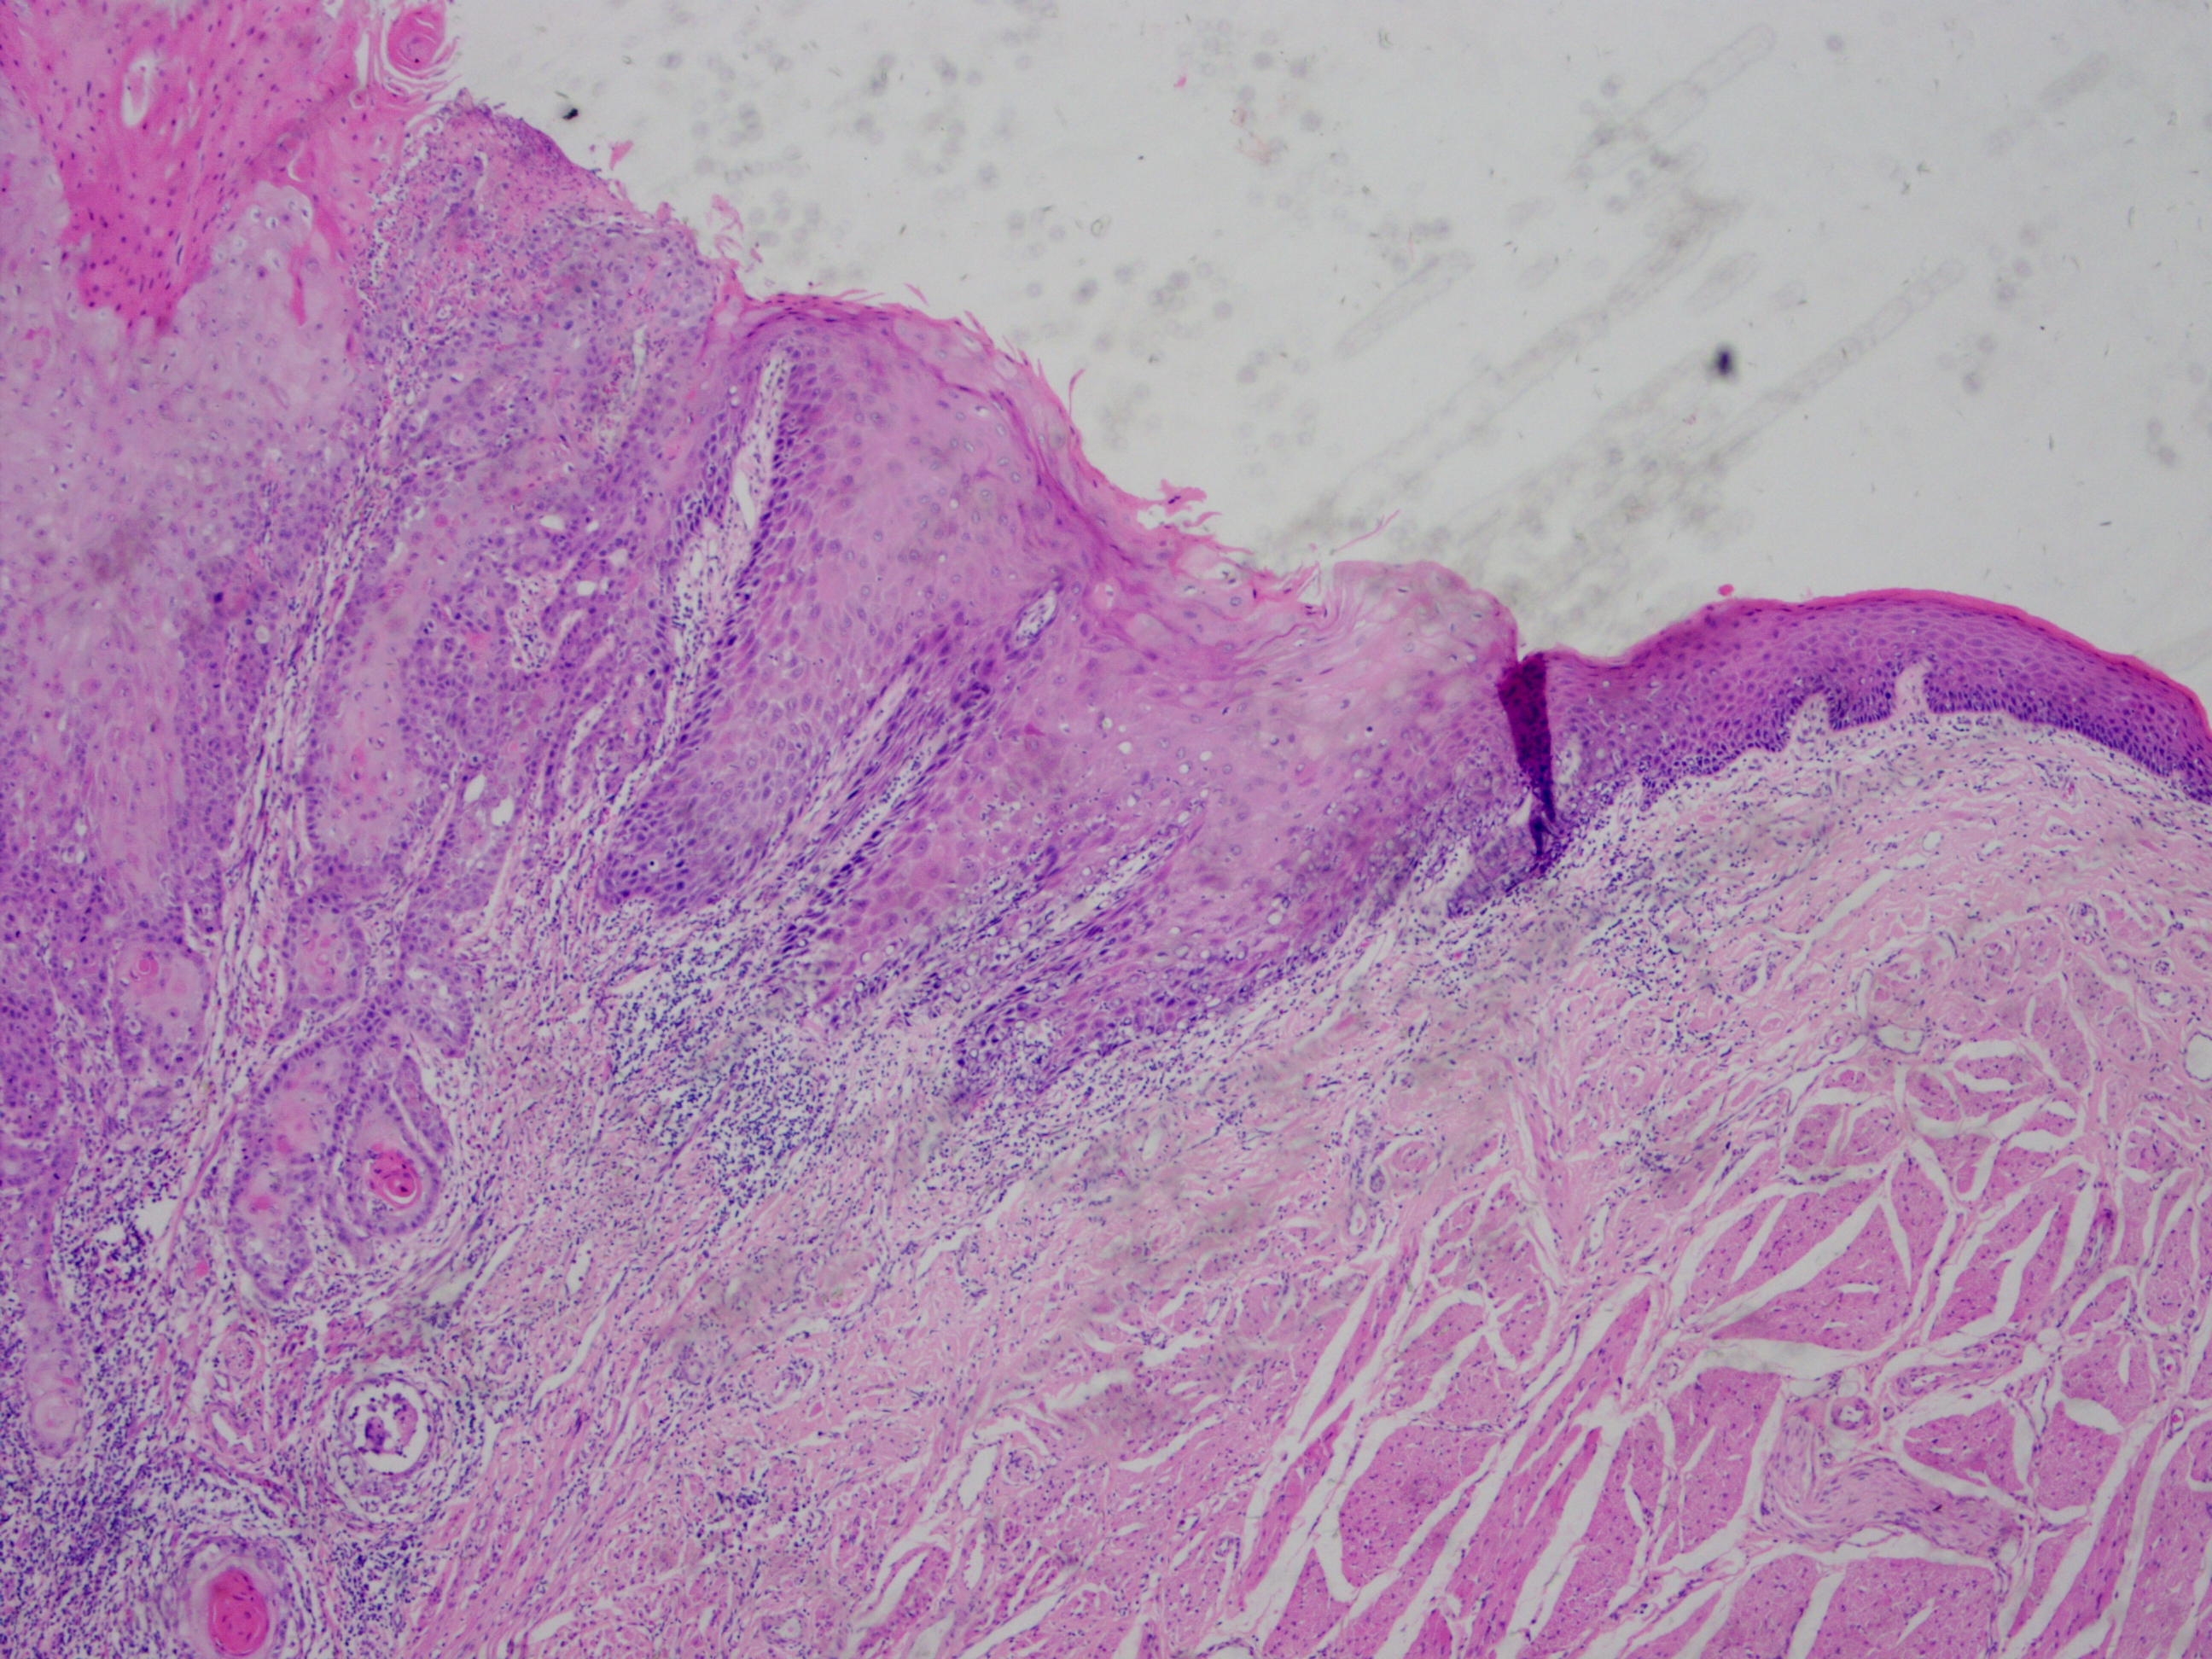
Above: total magnification 40×.
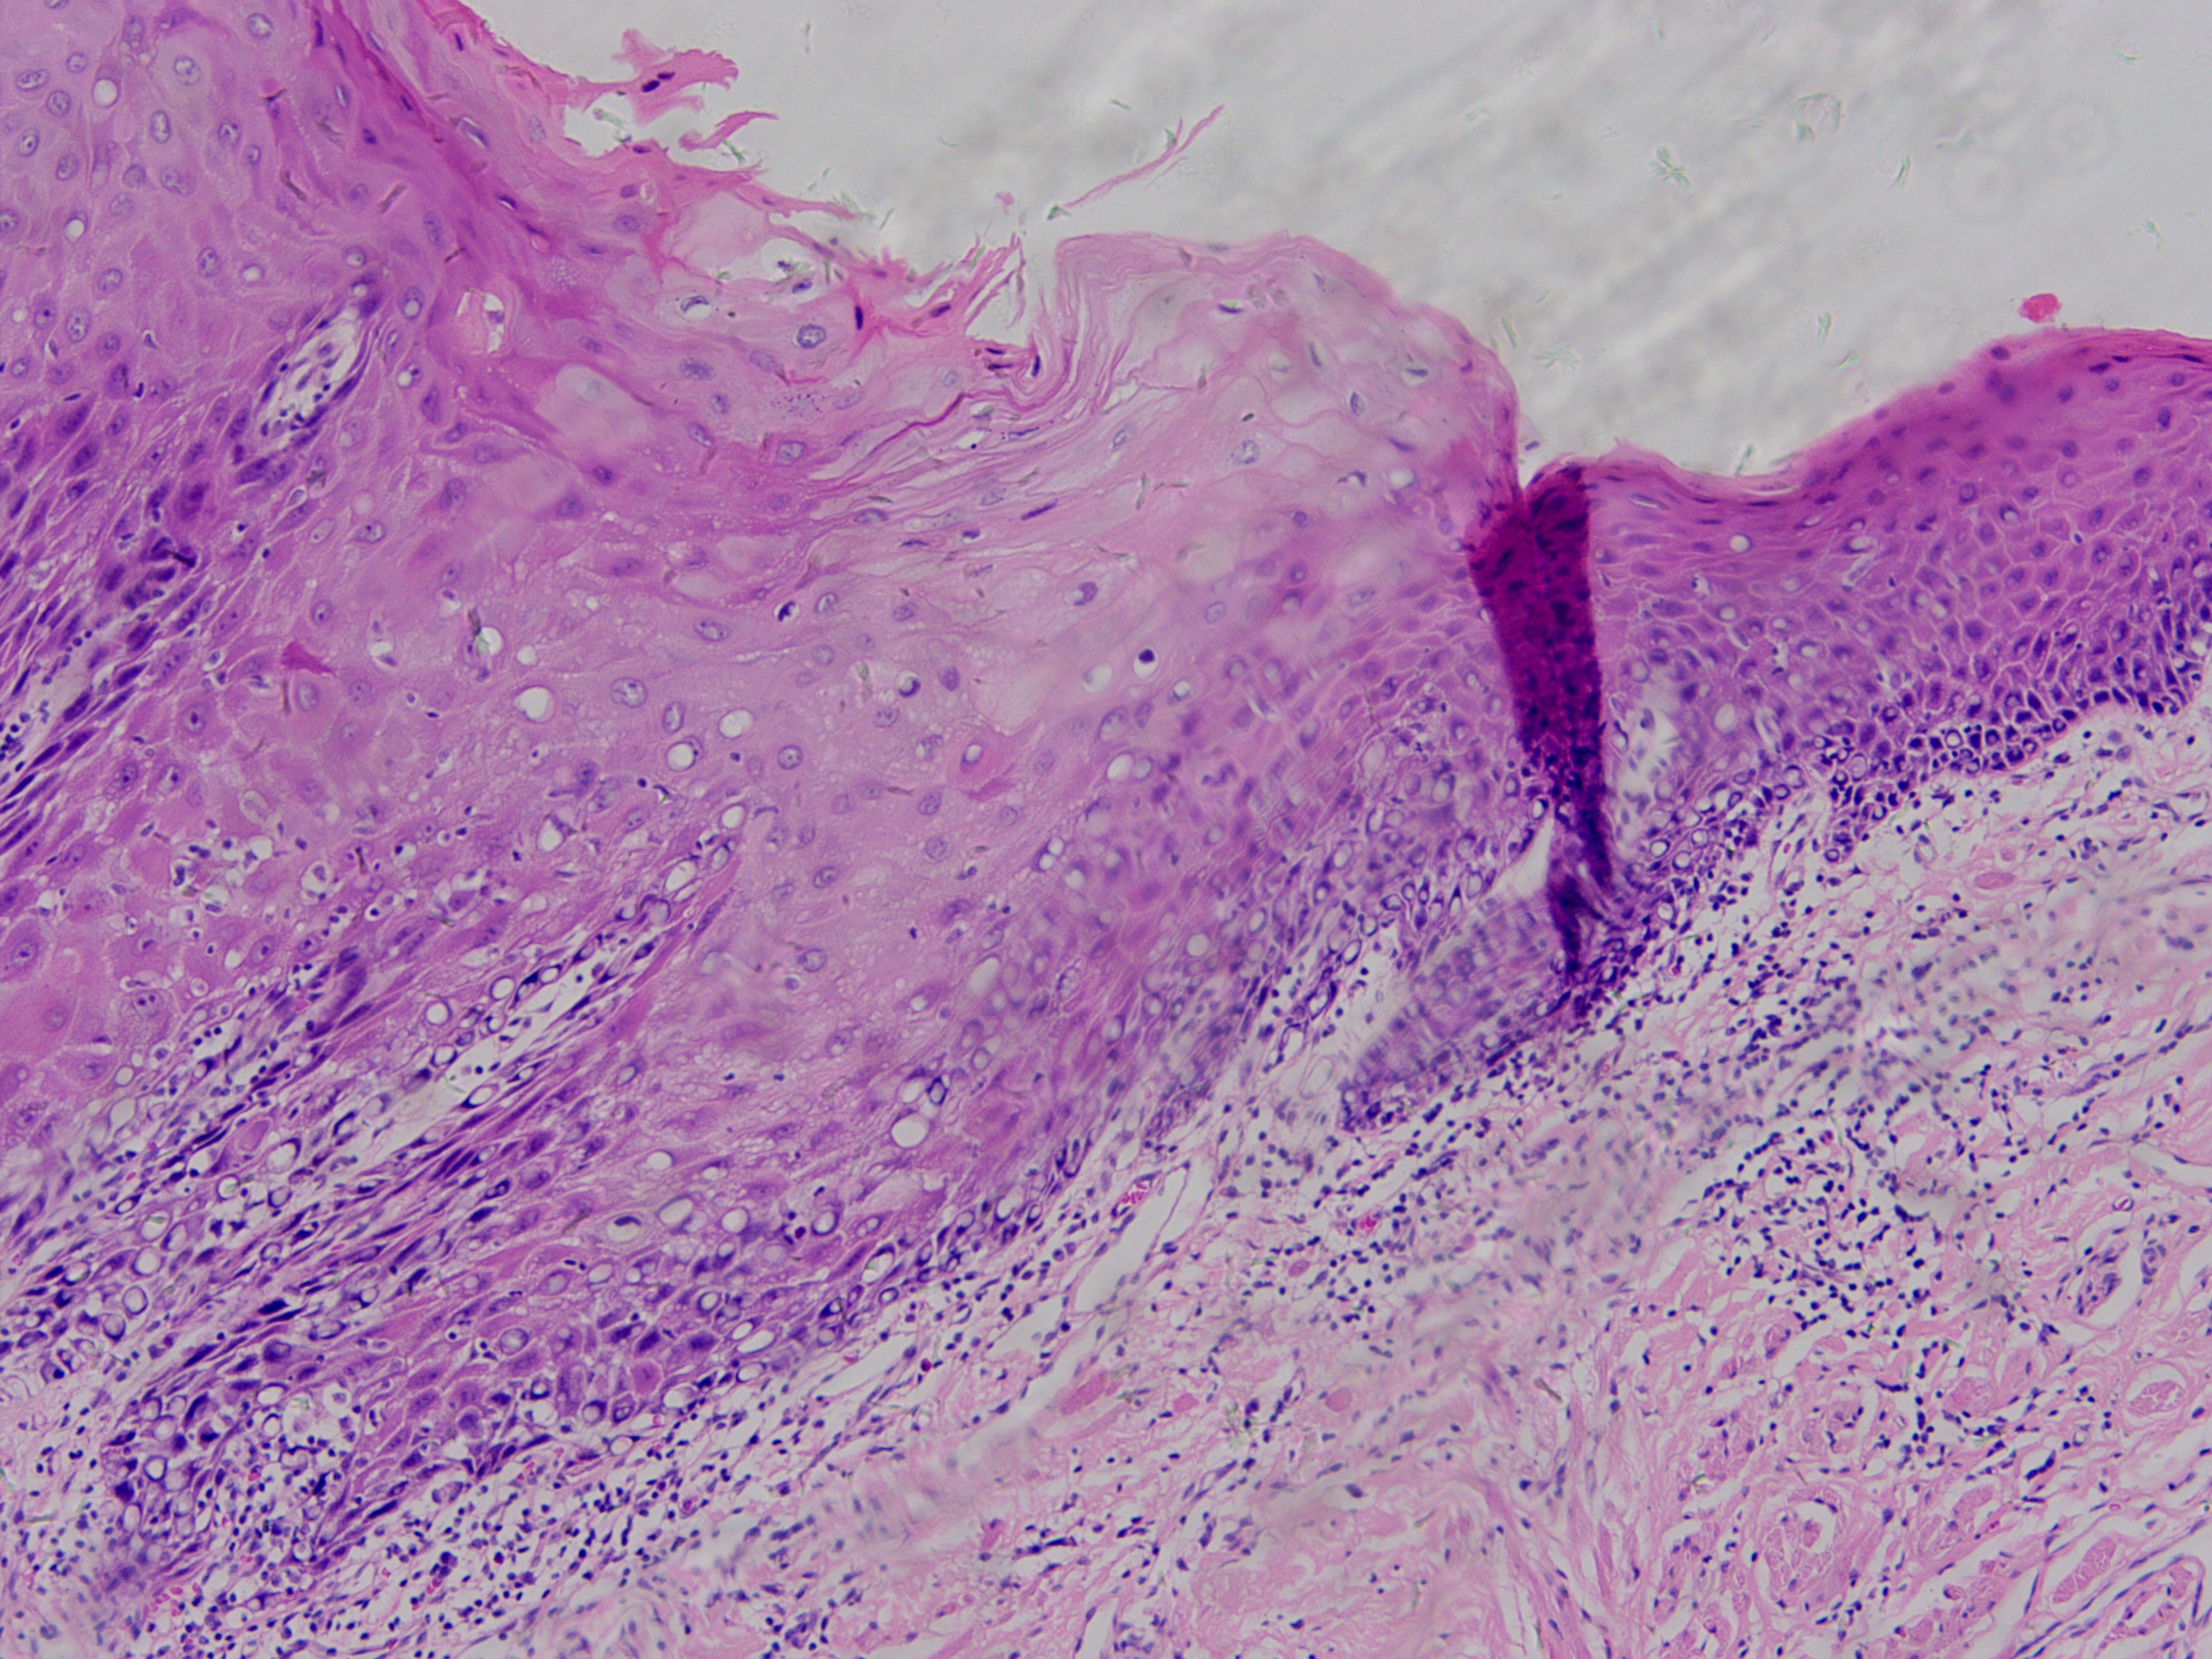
Above: total magnification 100×.
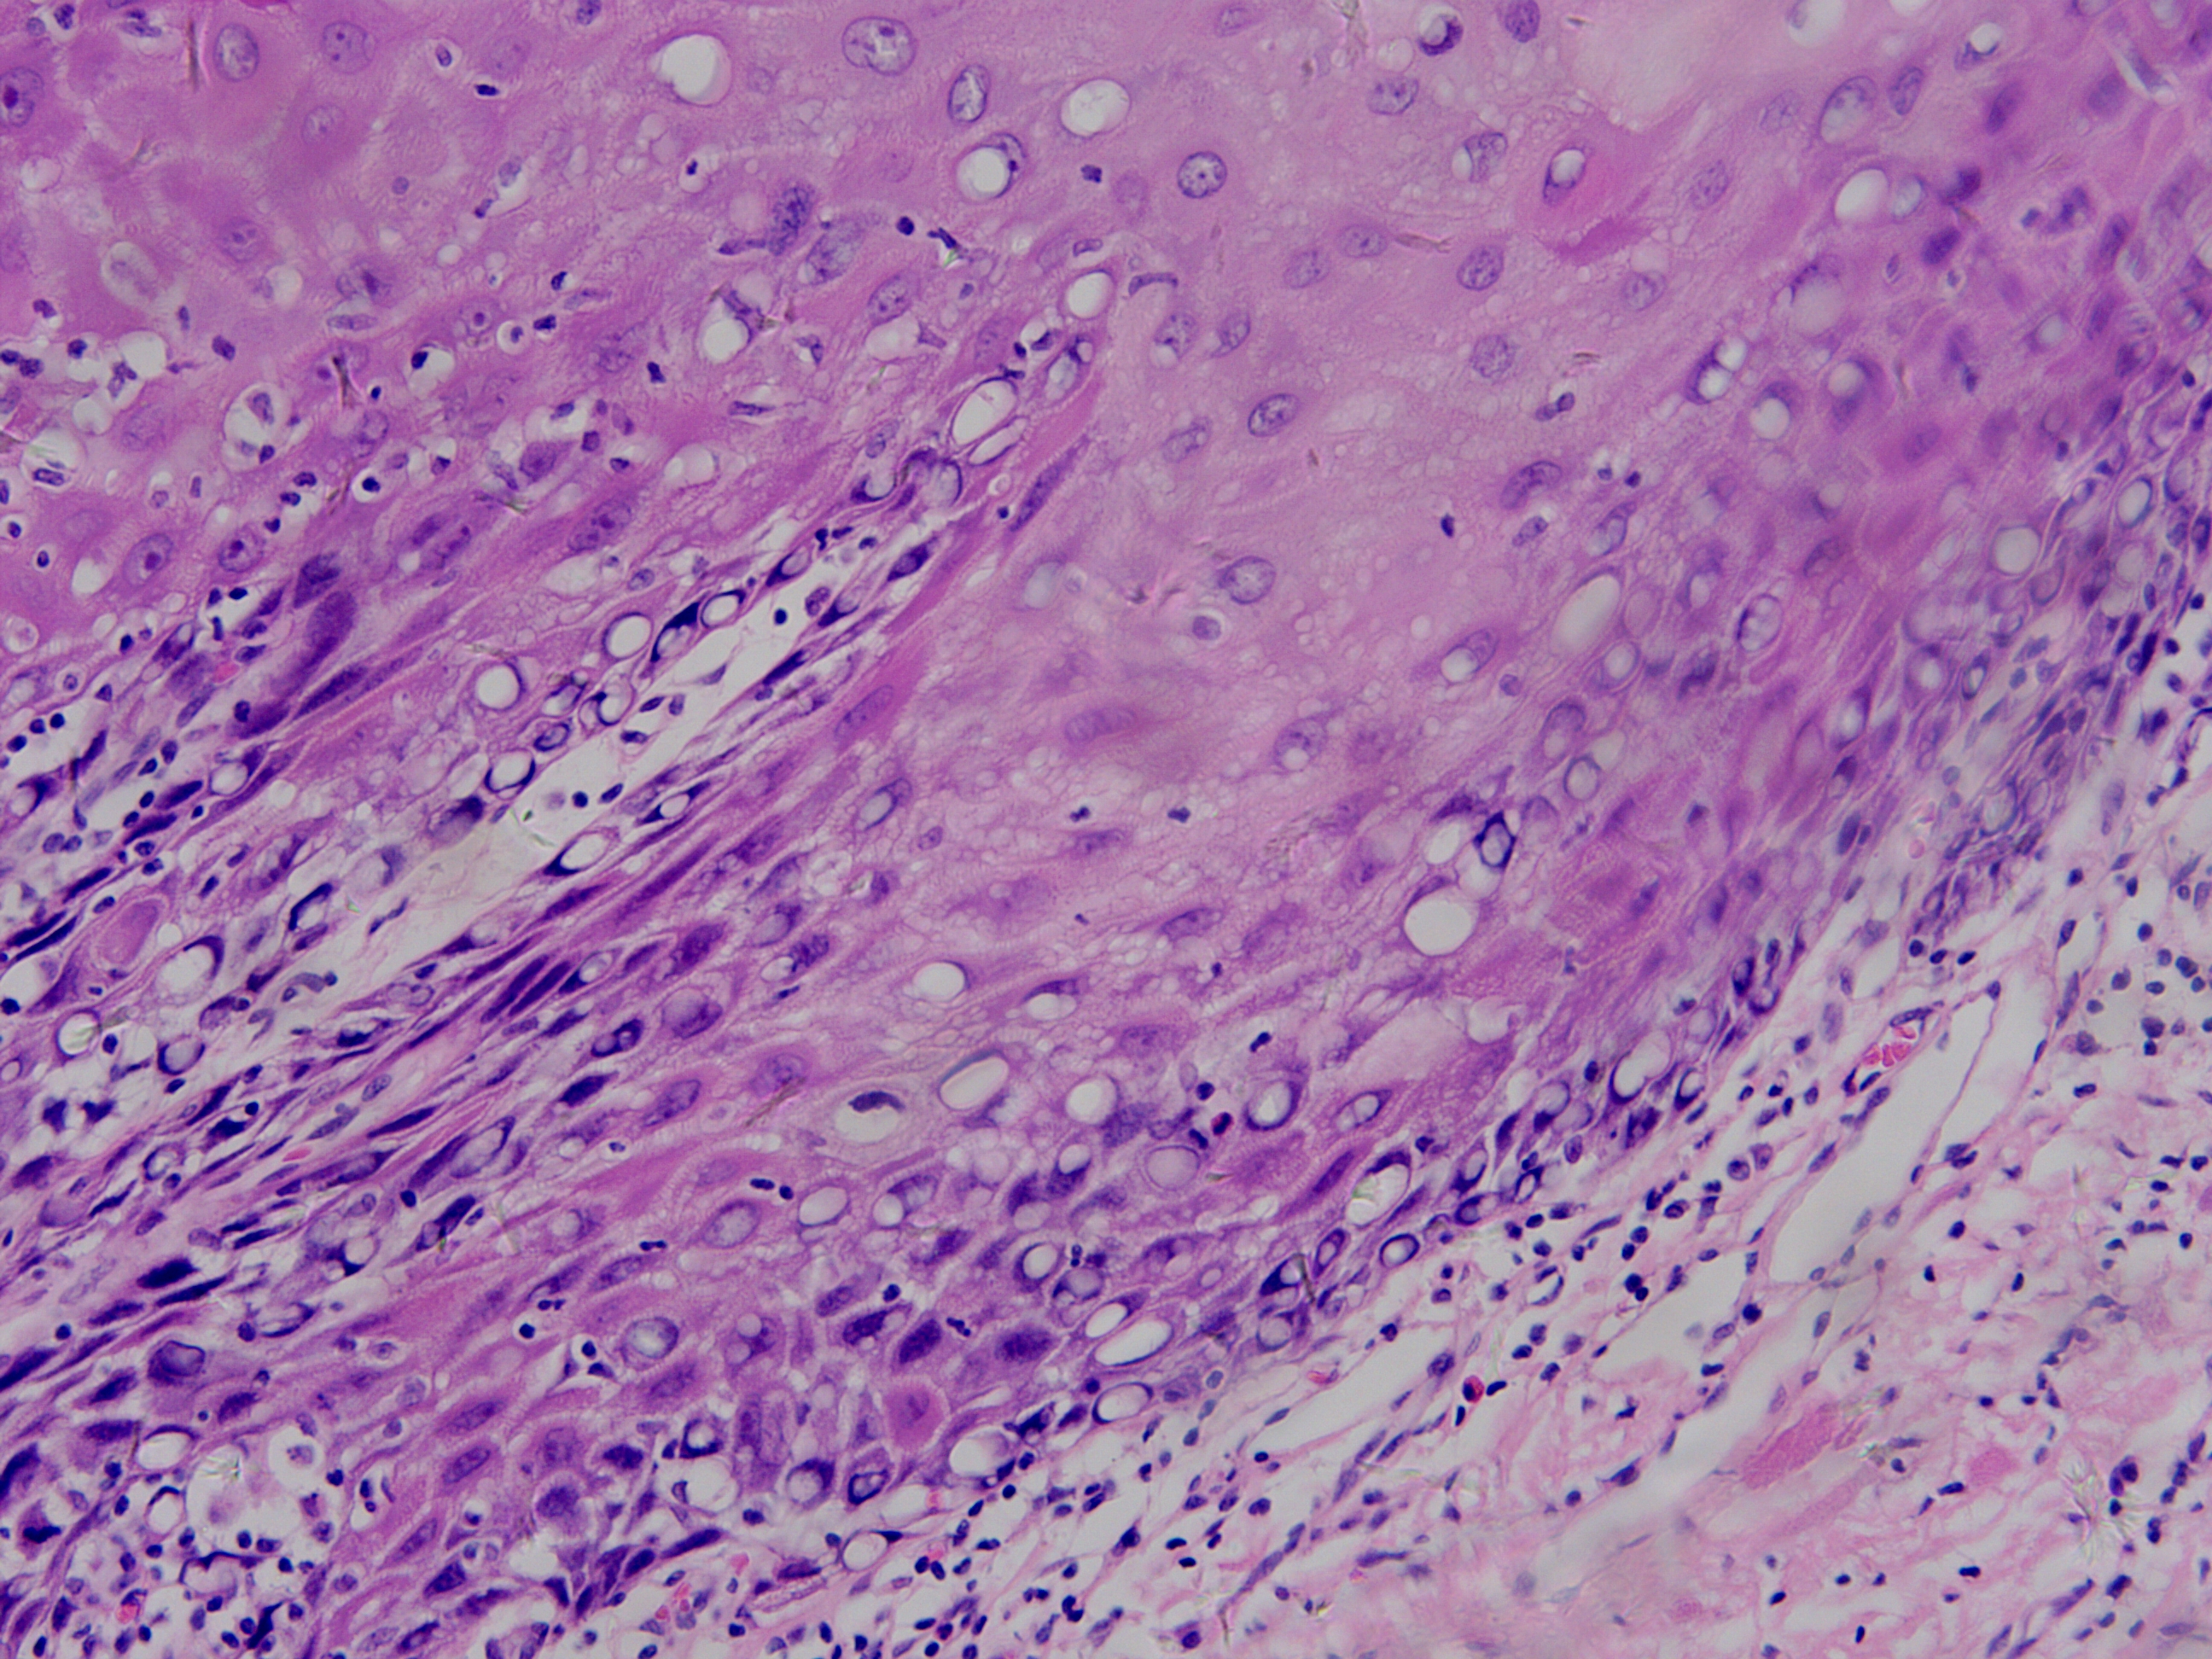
Above: total magnification 200×.
Light microscopy, hematoxylin and eosin stain, tissue from the tongue. In view is the tumor.
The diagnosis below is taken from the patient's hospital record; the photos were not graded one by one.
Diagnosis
Well differentiated squamous cell carcinoma (G1).